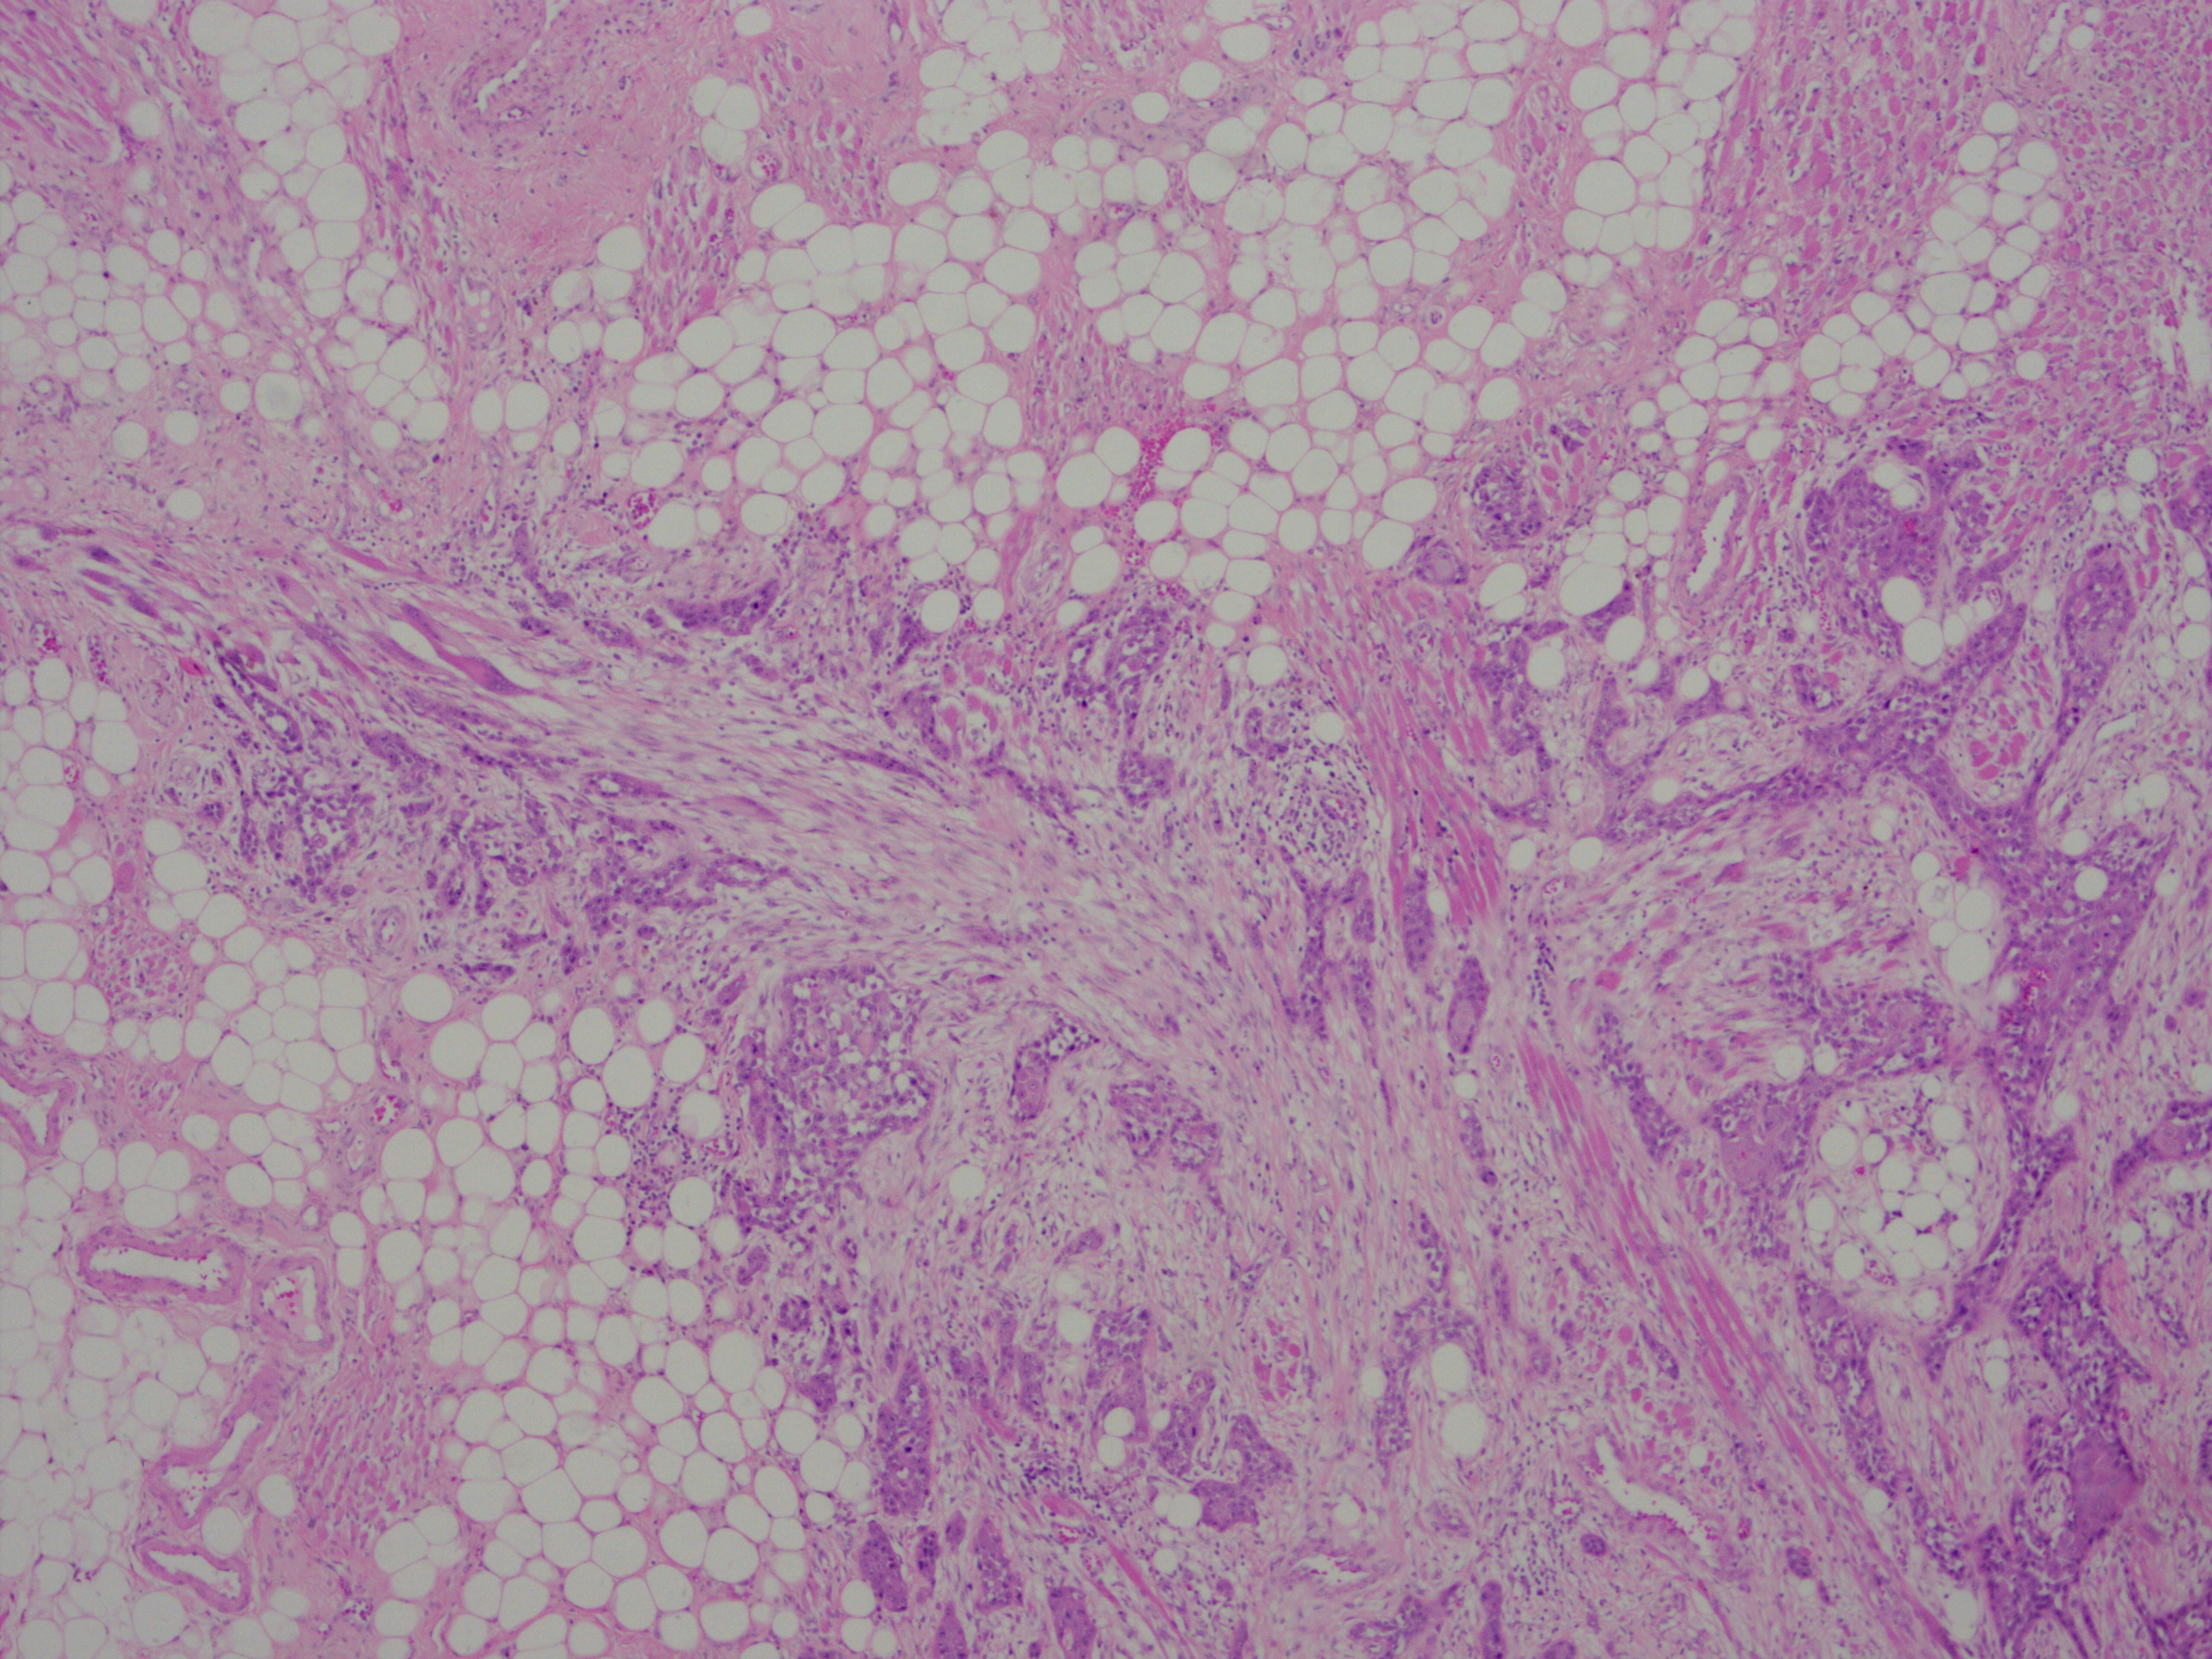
View 1: original magnification x40.
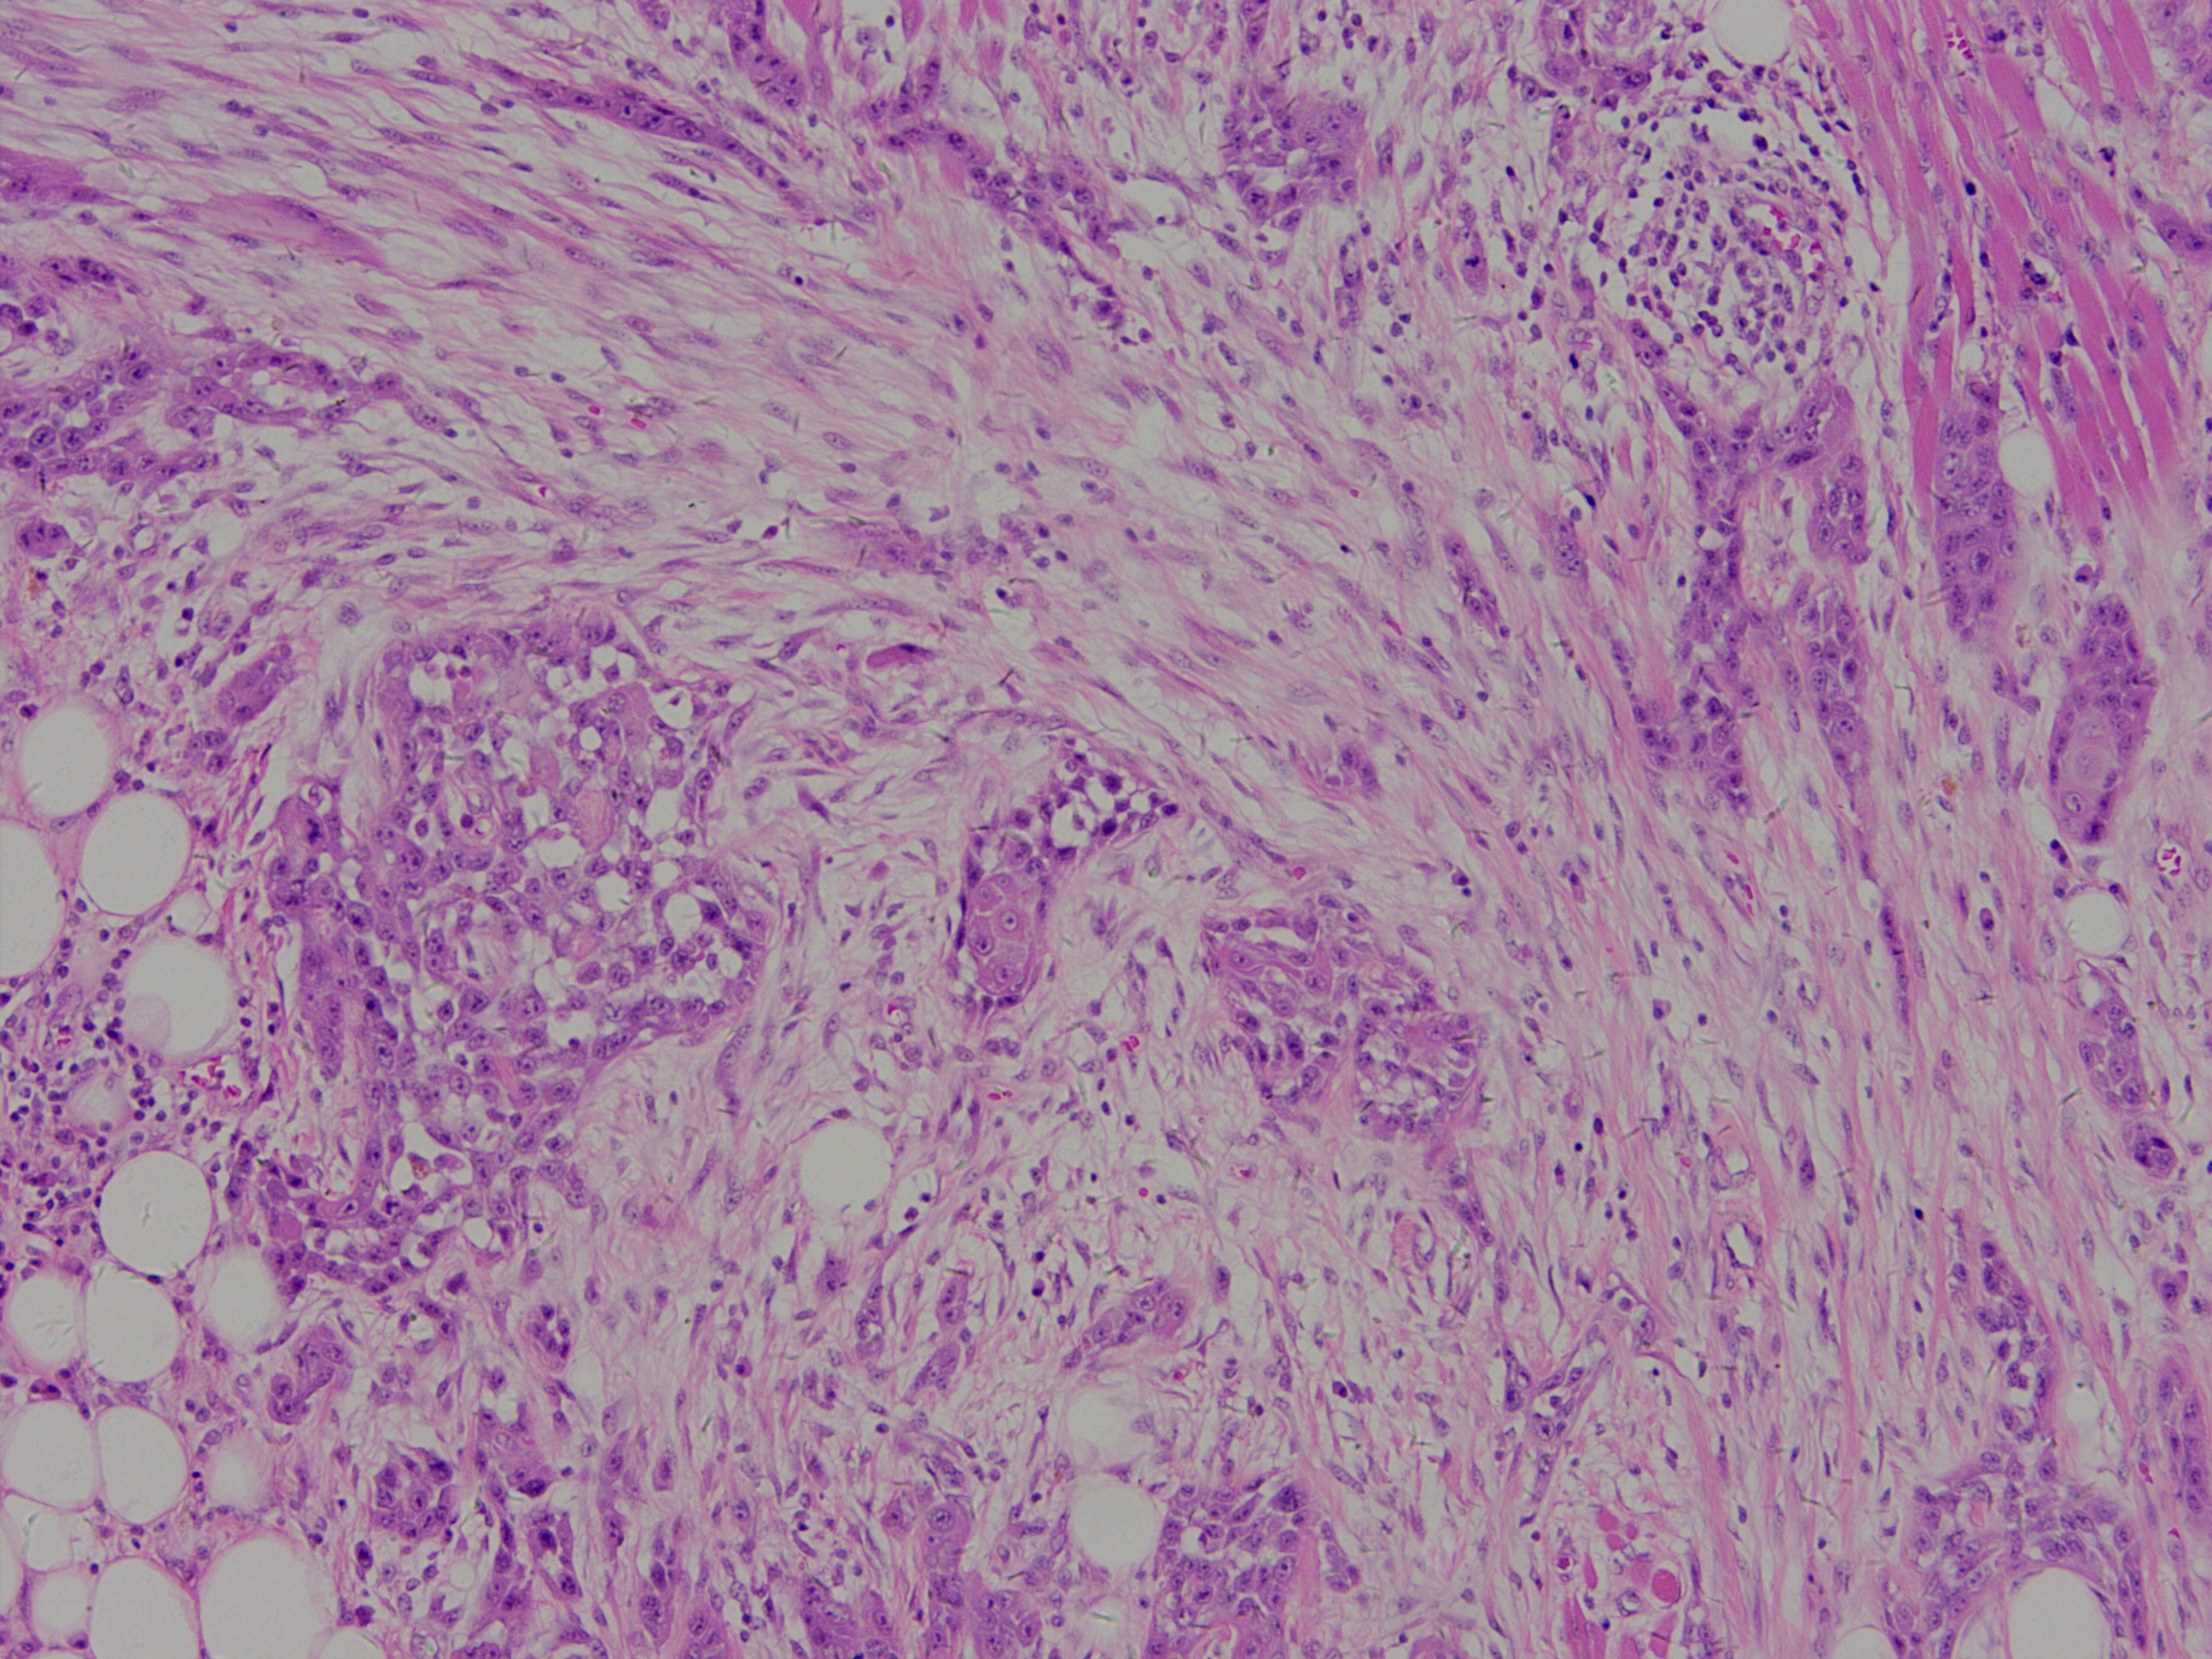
View 2: original magnification x100.
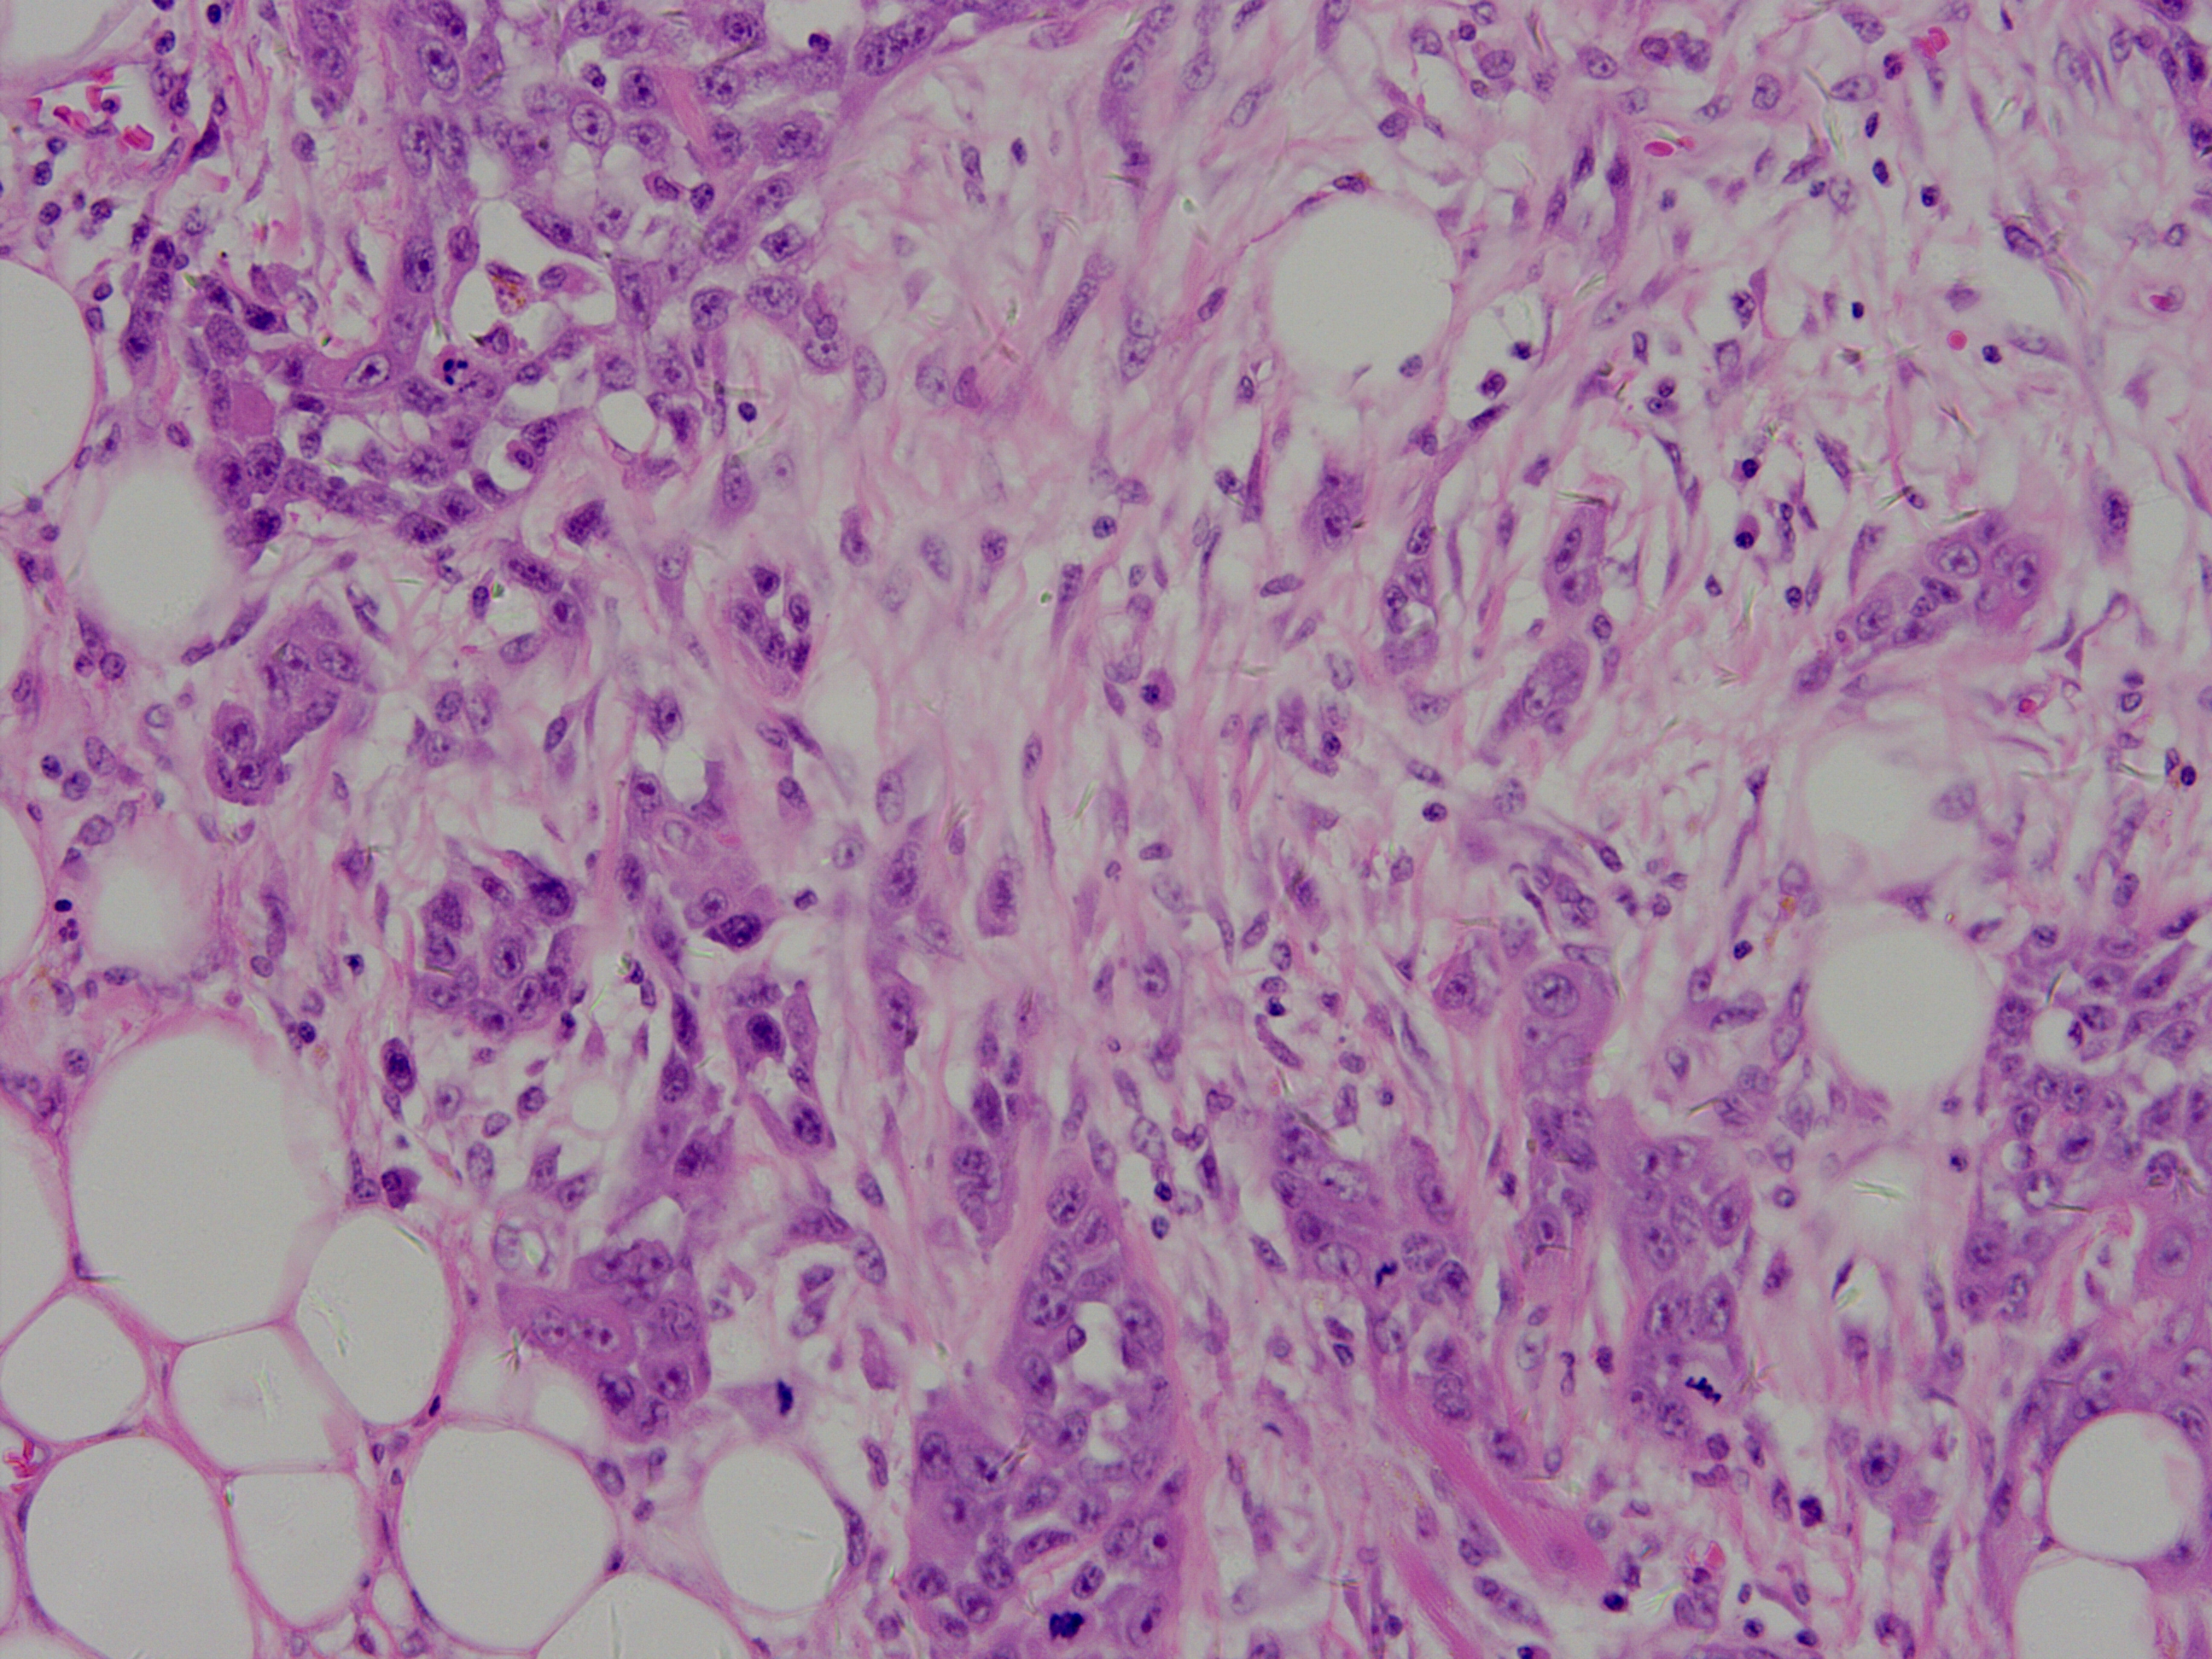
View 3: original magnification x200.
H&E section from the gingiva or jaw showing the center of the lesion.
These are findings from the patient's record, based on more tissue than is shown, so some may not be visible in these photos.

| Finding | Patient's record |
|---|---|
| Diagnosis | oral squamous cell carcinoma |
| Tumor differentiation | moderately differentiated |
| Perineural invasion | present |
| Vascular invasion | present |
| Lymph node metastasis | present |
| Resection margin | negative |